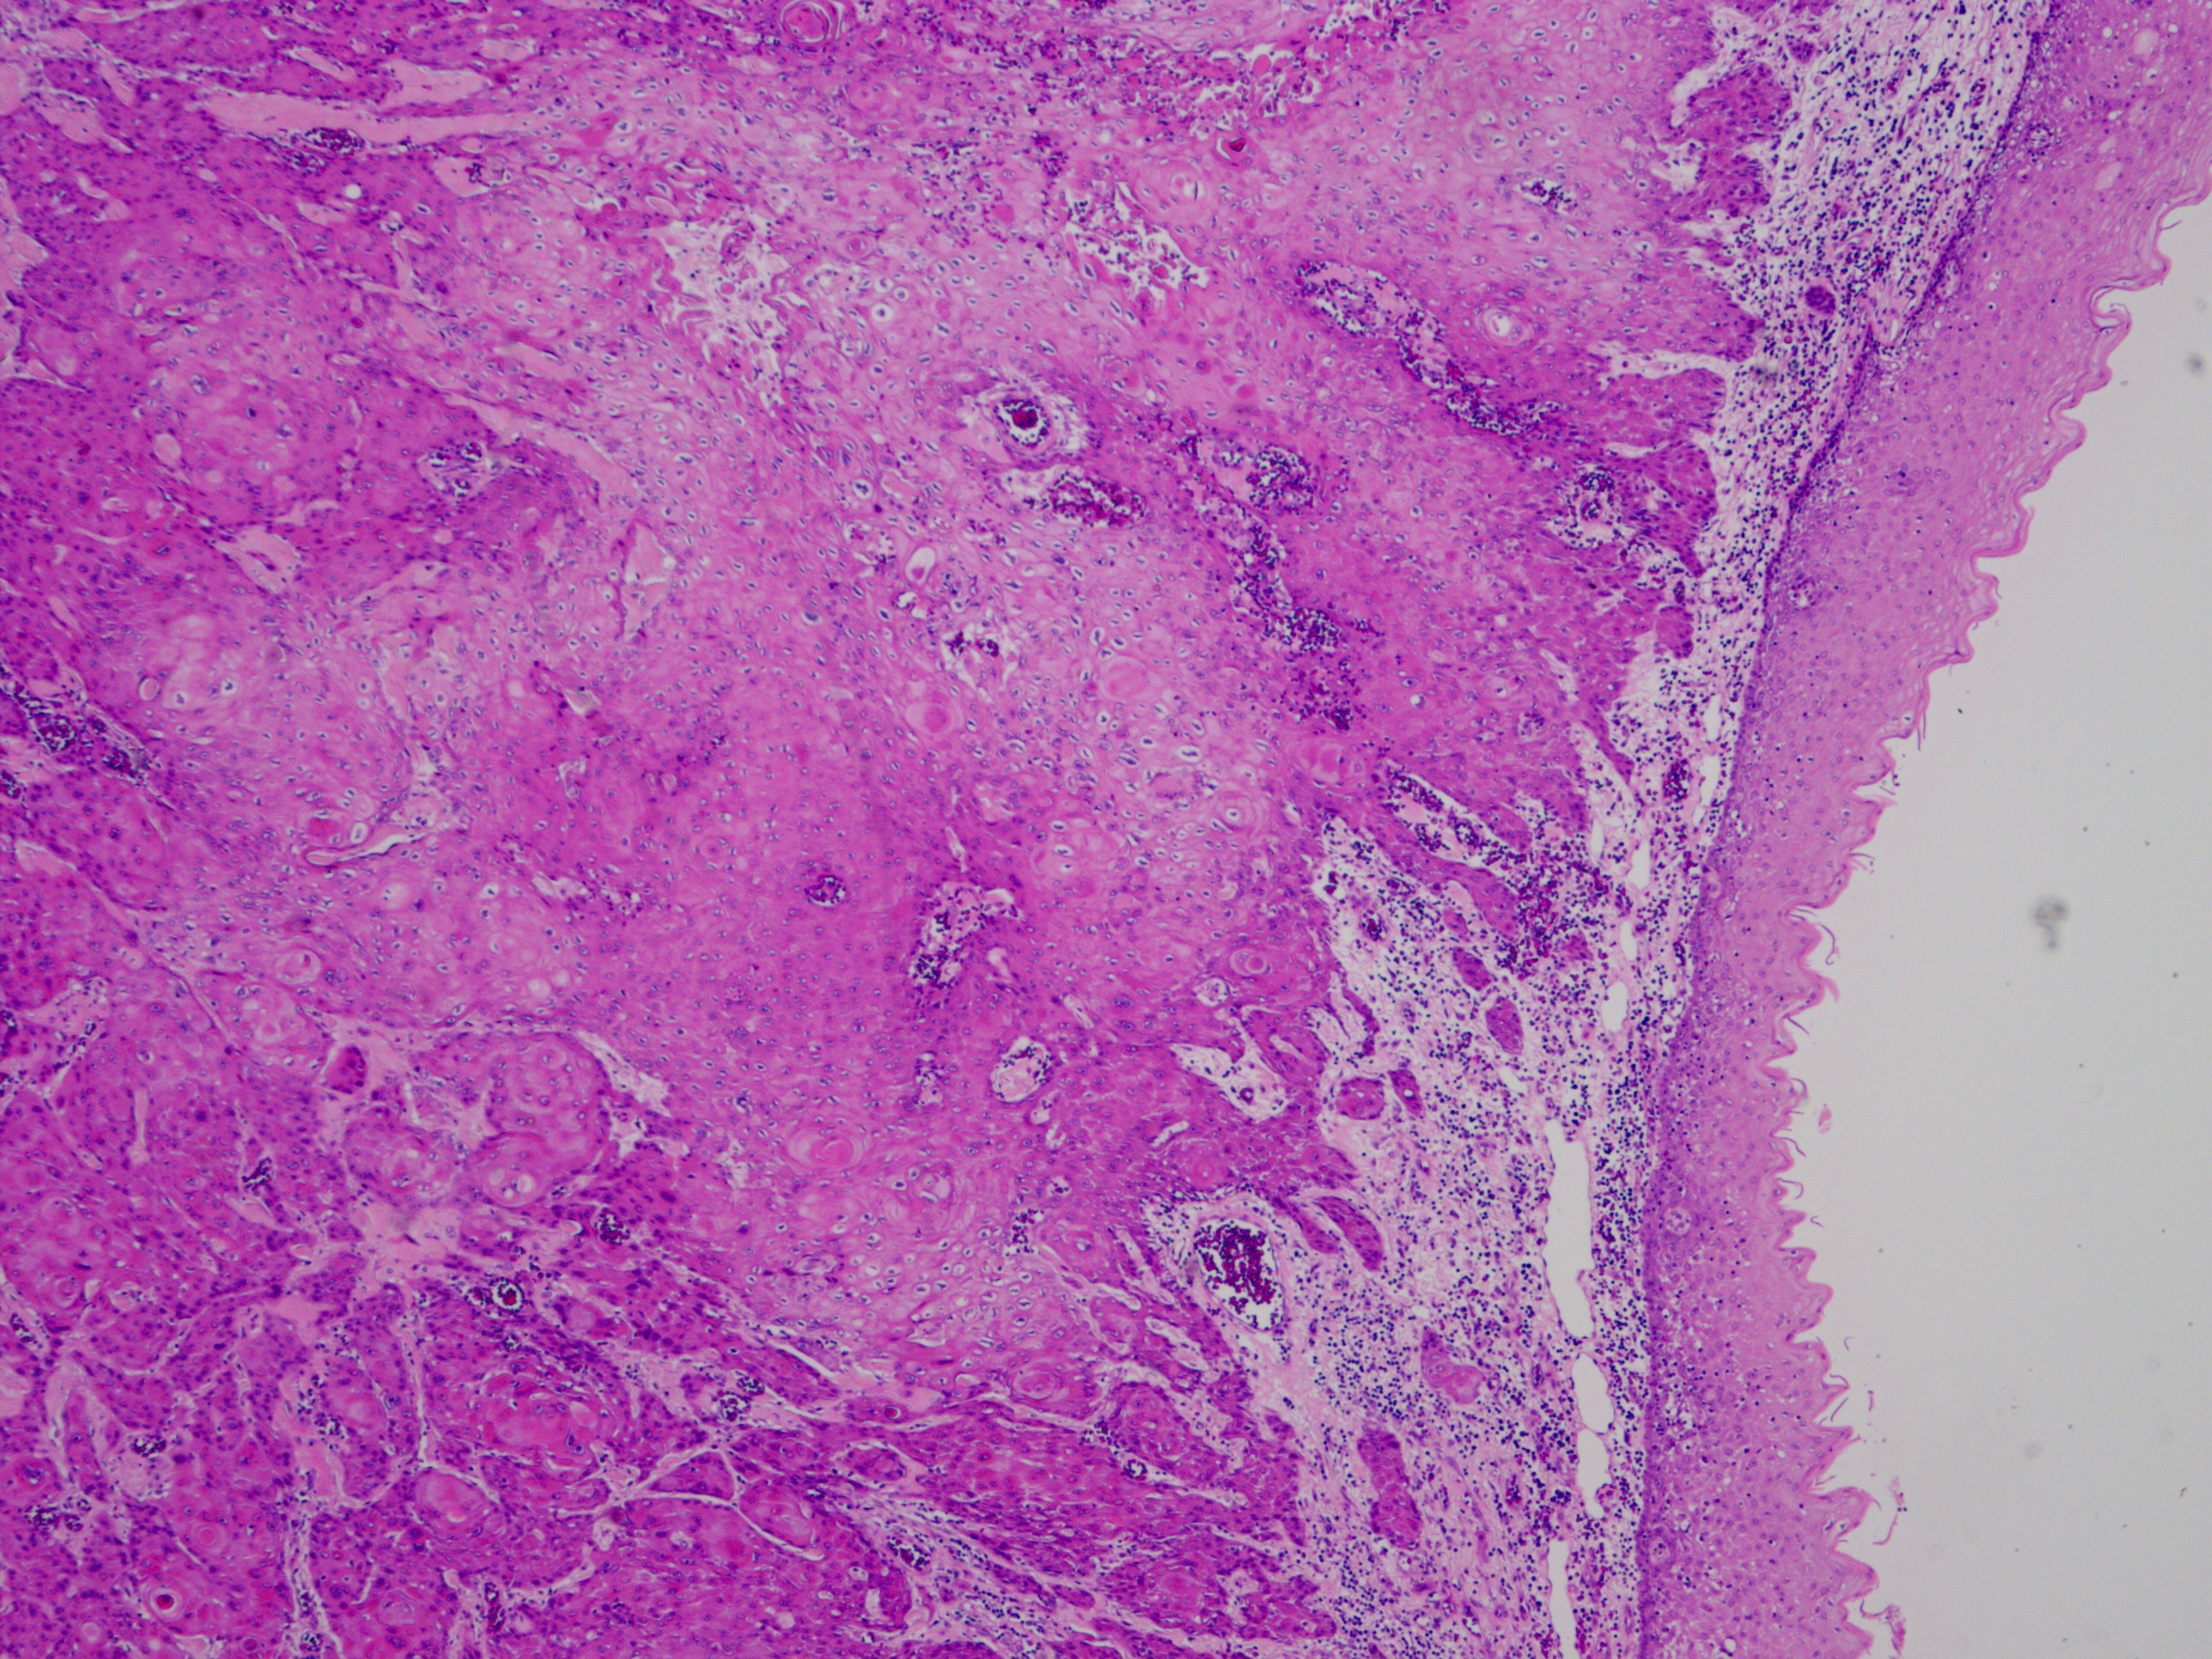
Image 1: H&E stain, total magnification 40×.
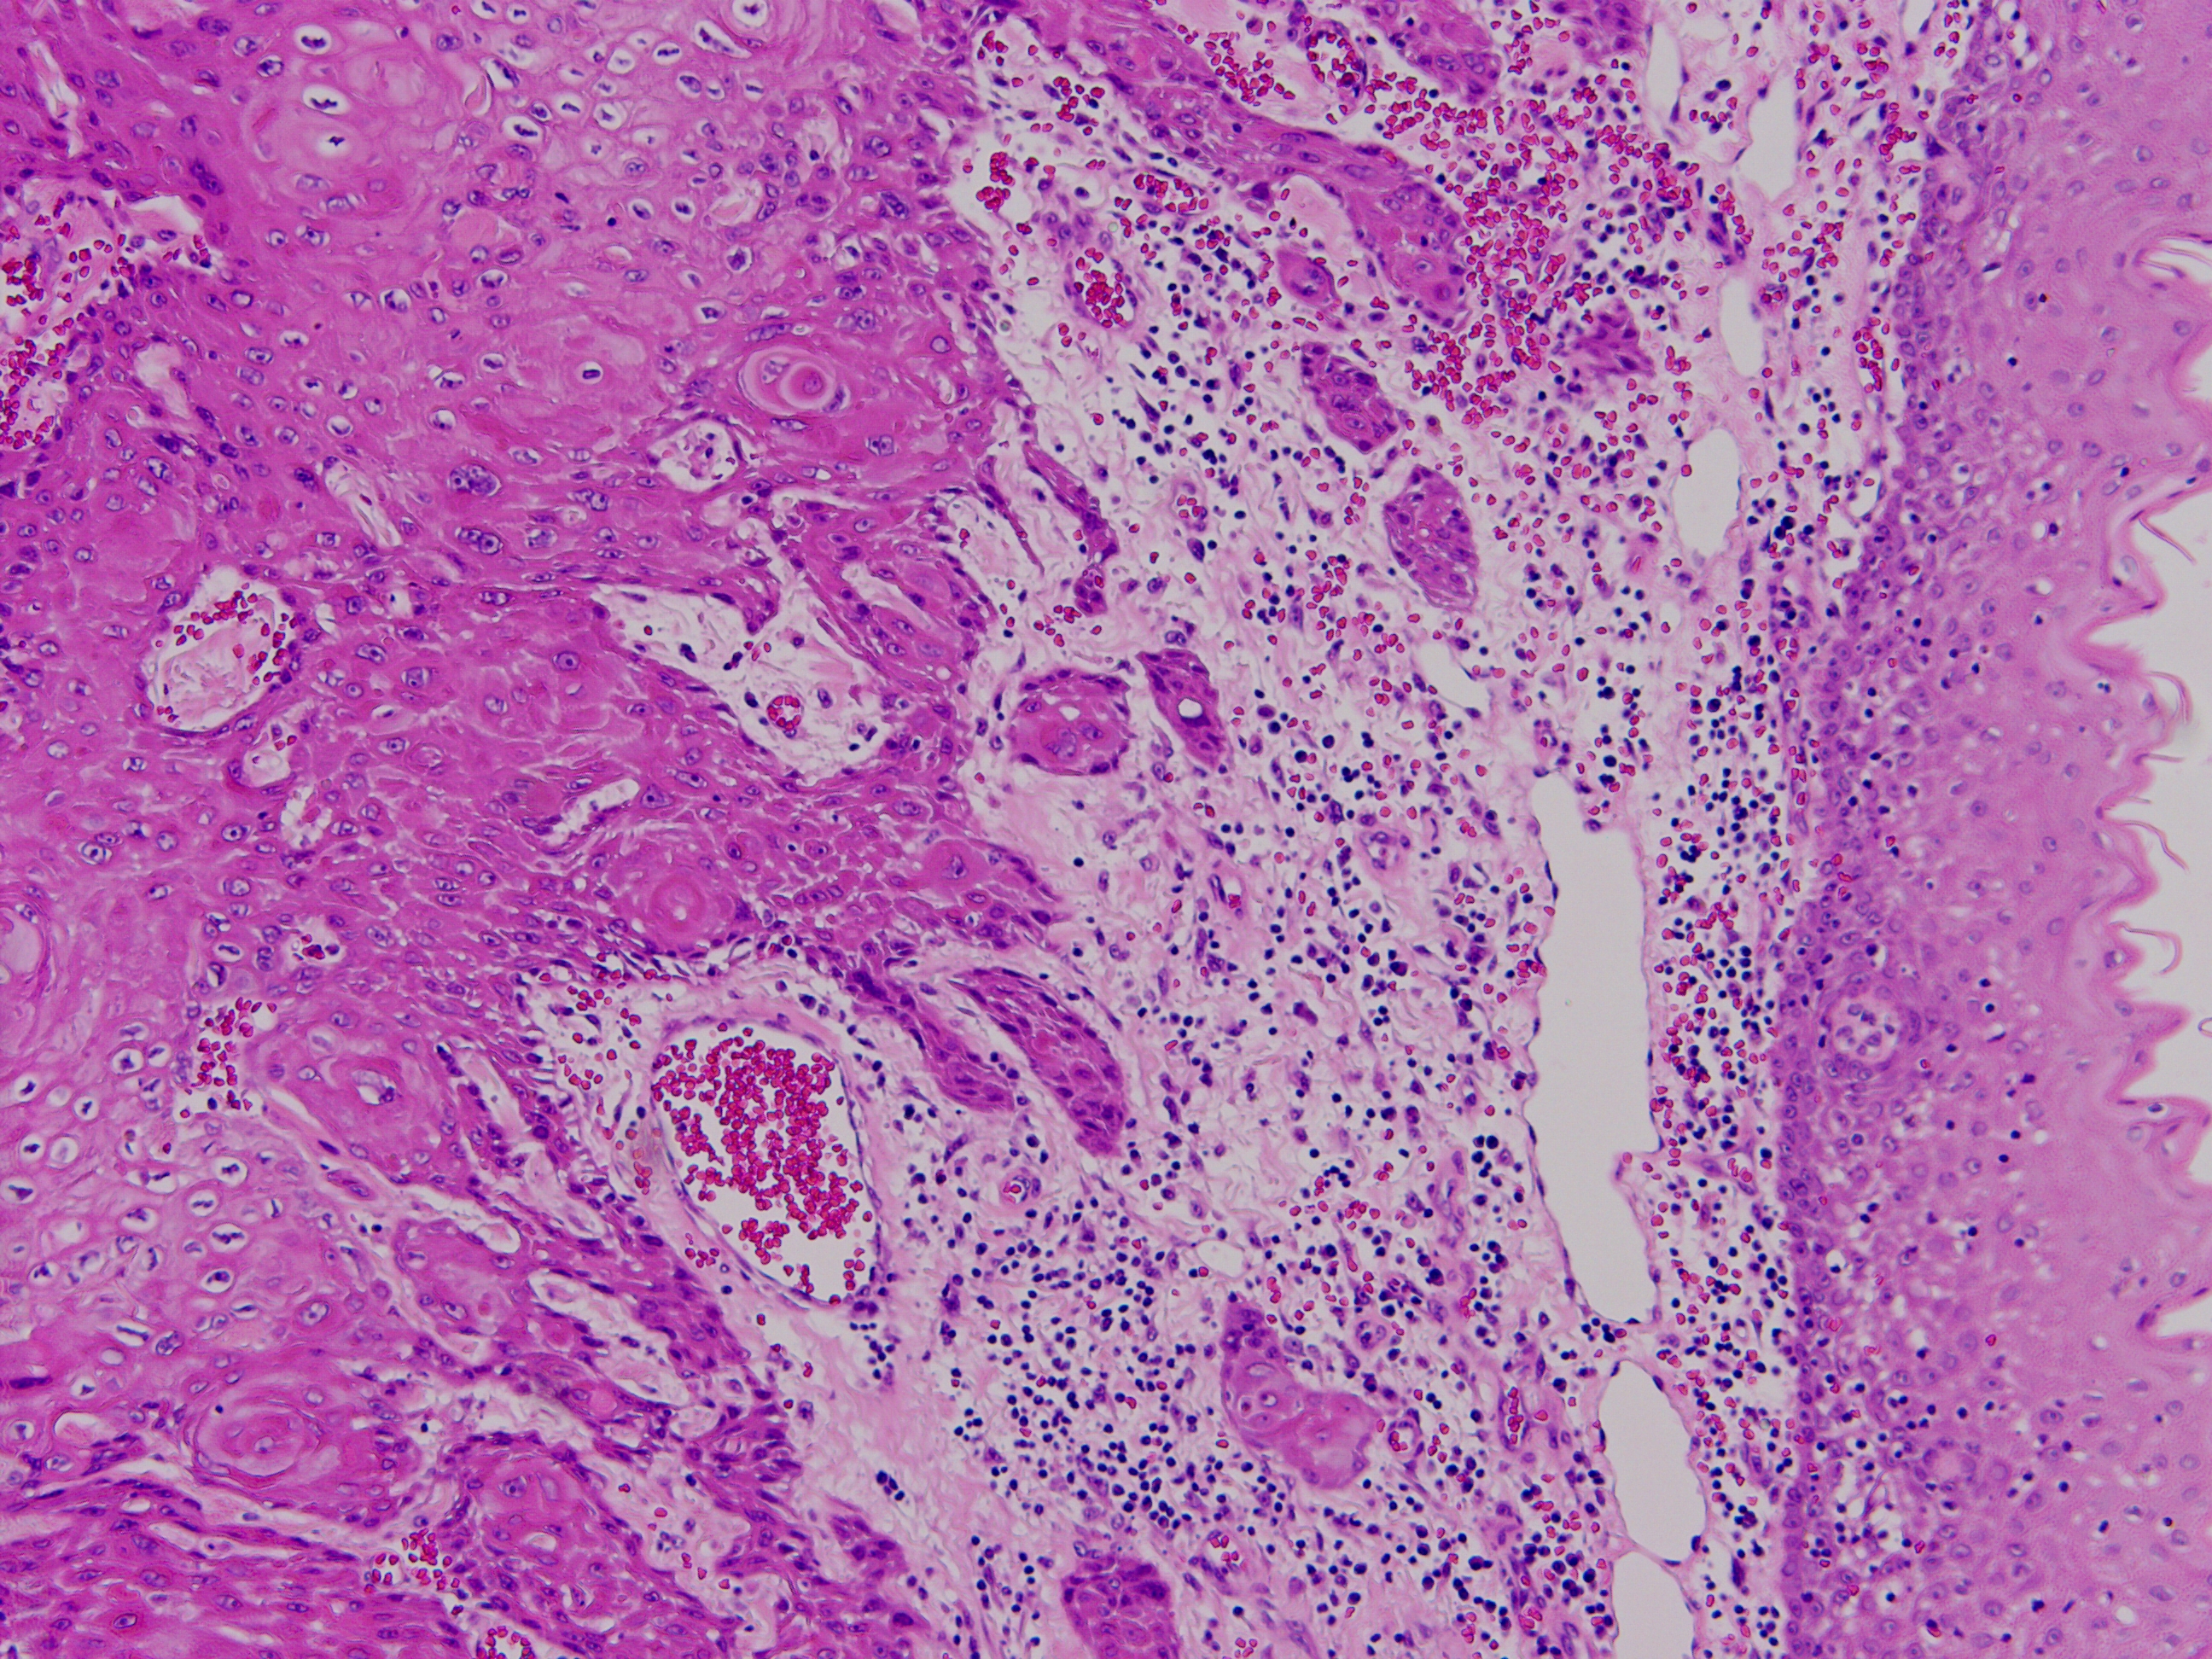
Image 2: H&E stain, total magnification 100×.
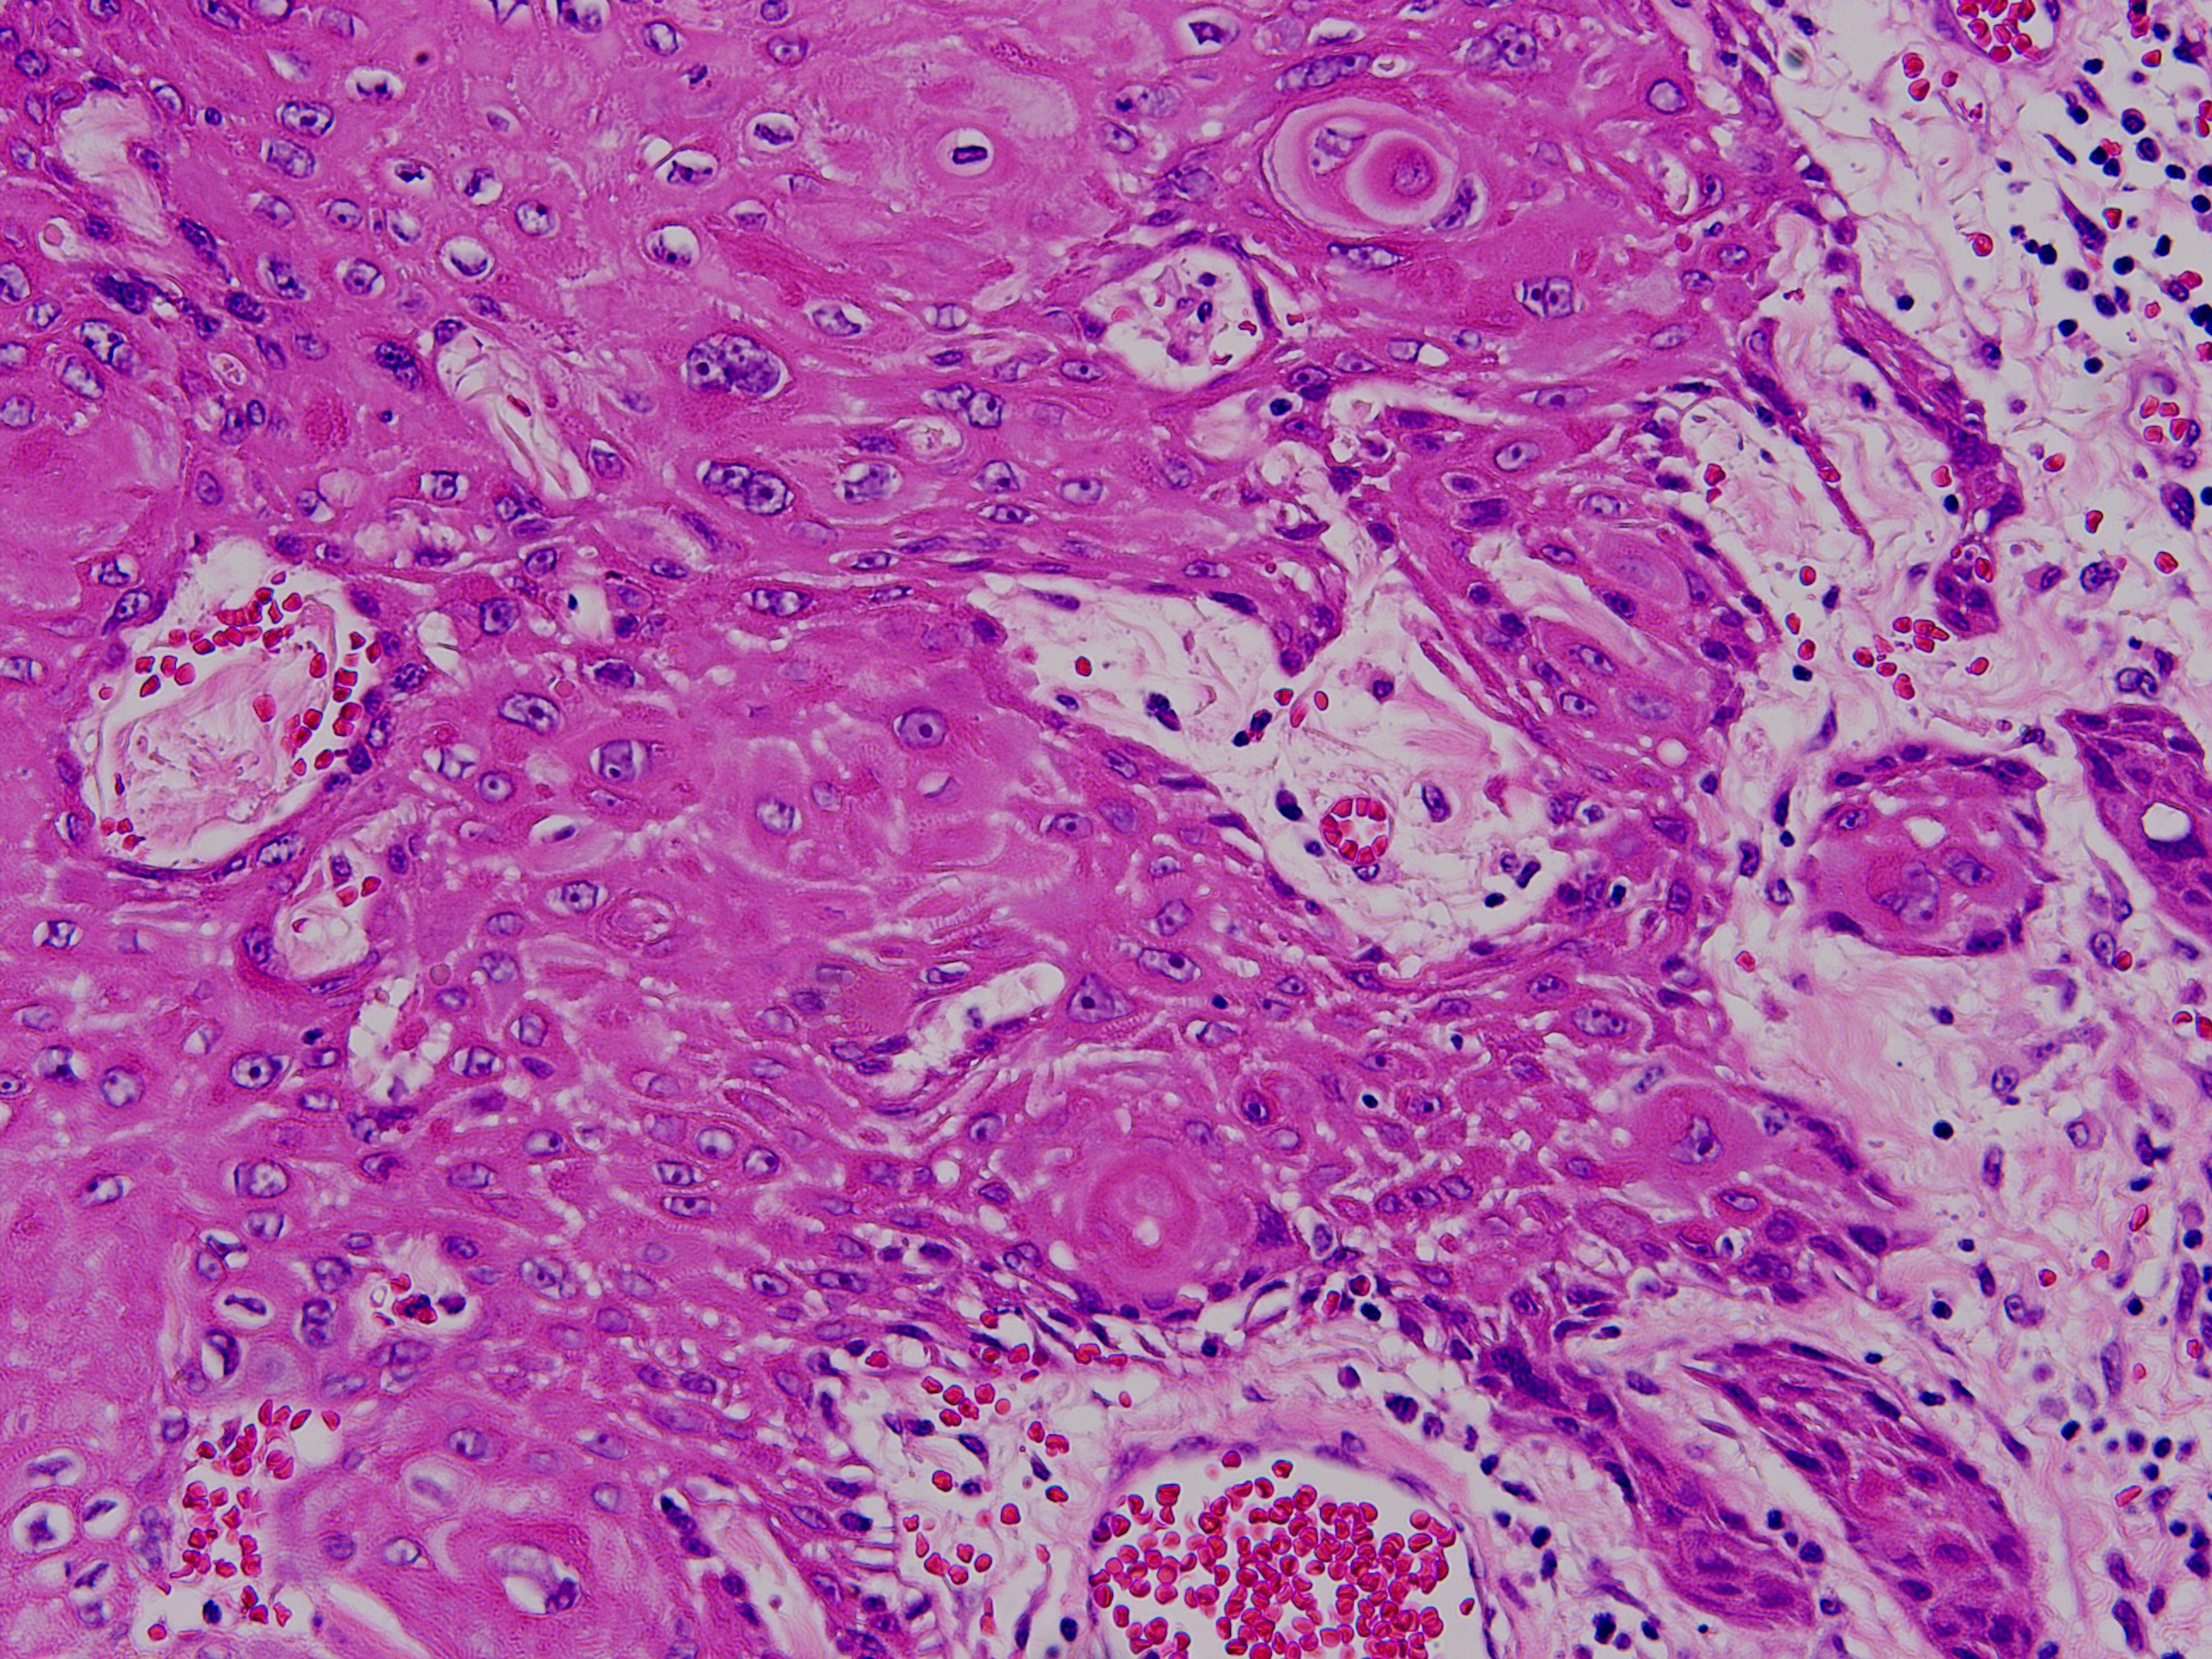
Image 3: H&E stain, total magnification 200×.
H&E section from the gingiva or jaw showing the lesion.
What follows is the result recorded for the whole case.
{
  "diagnosis": "squamous cell carcinoma",
  "differentiation": "moderately differentiated"
}